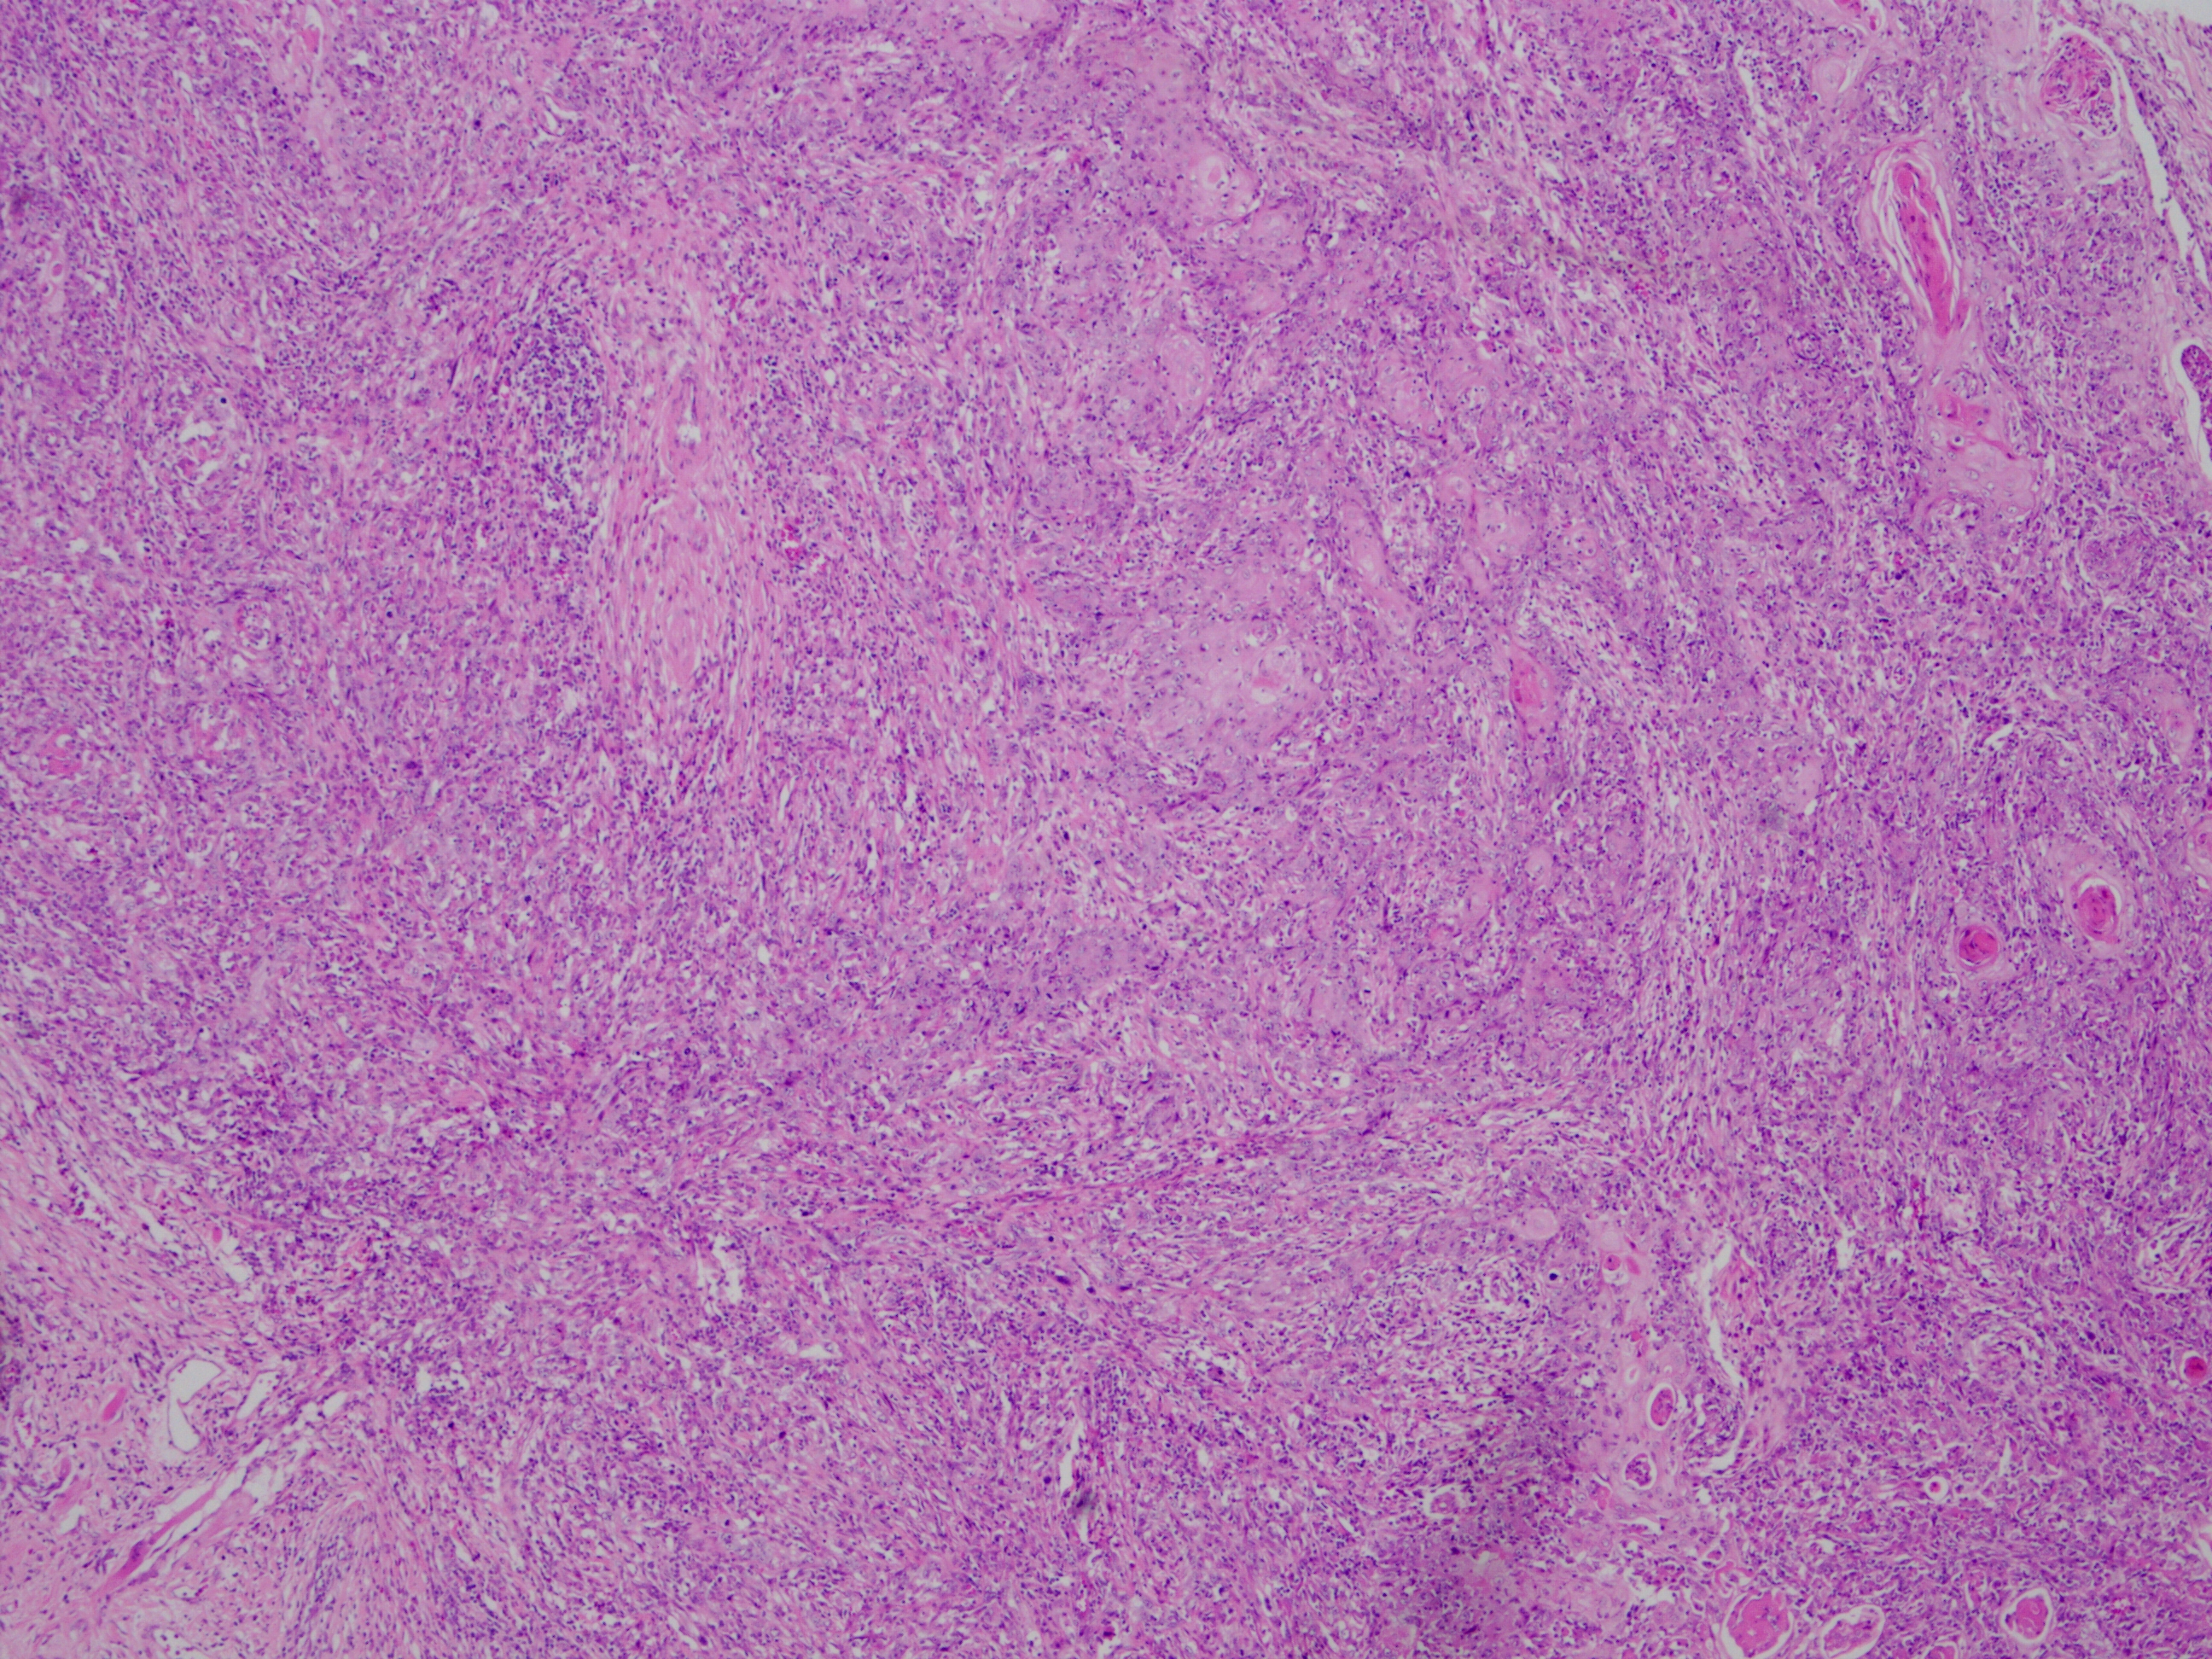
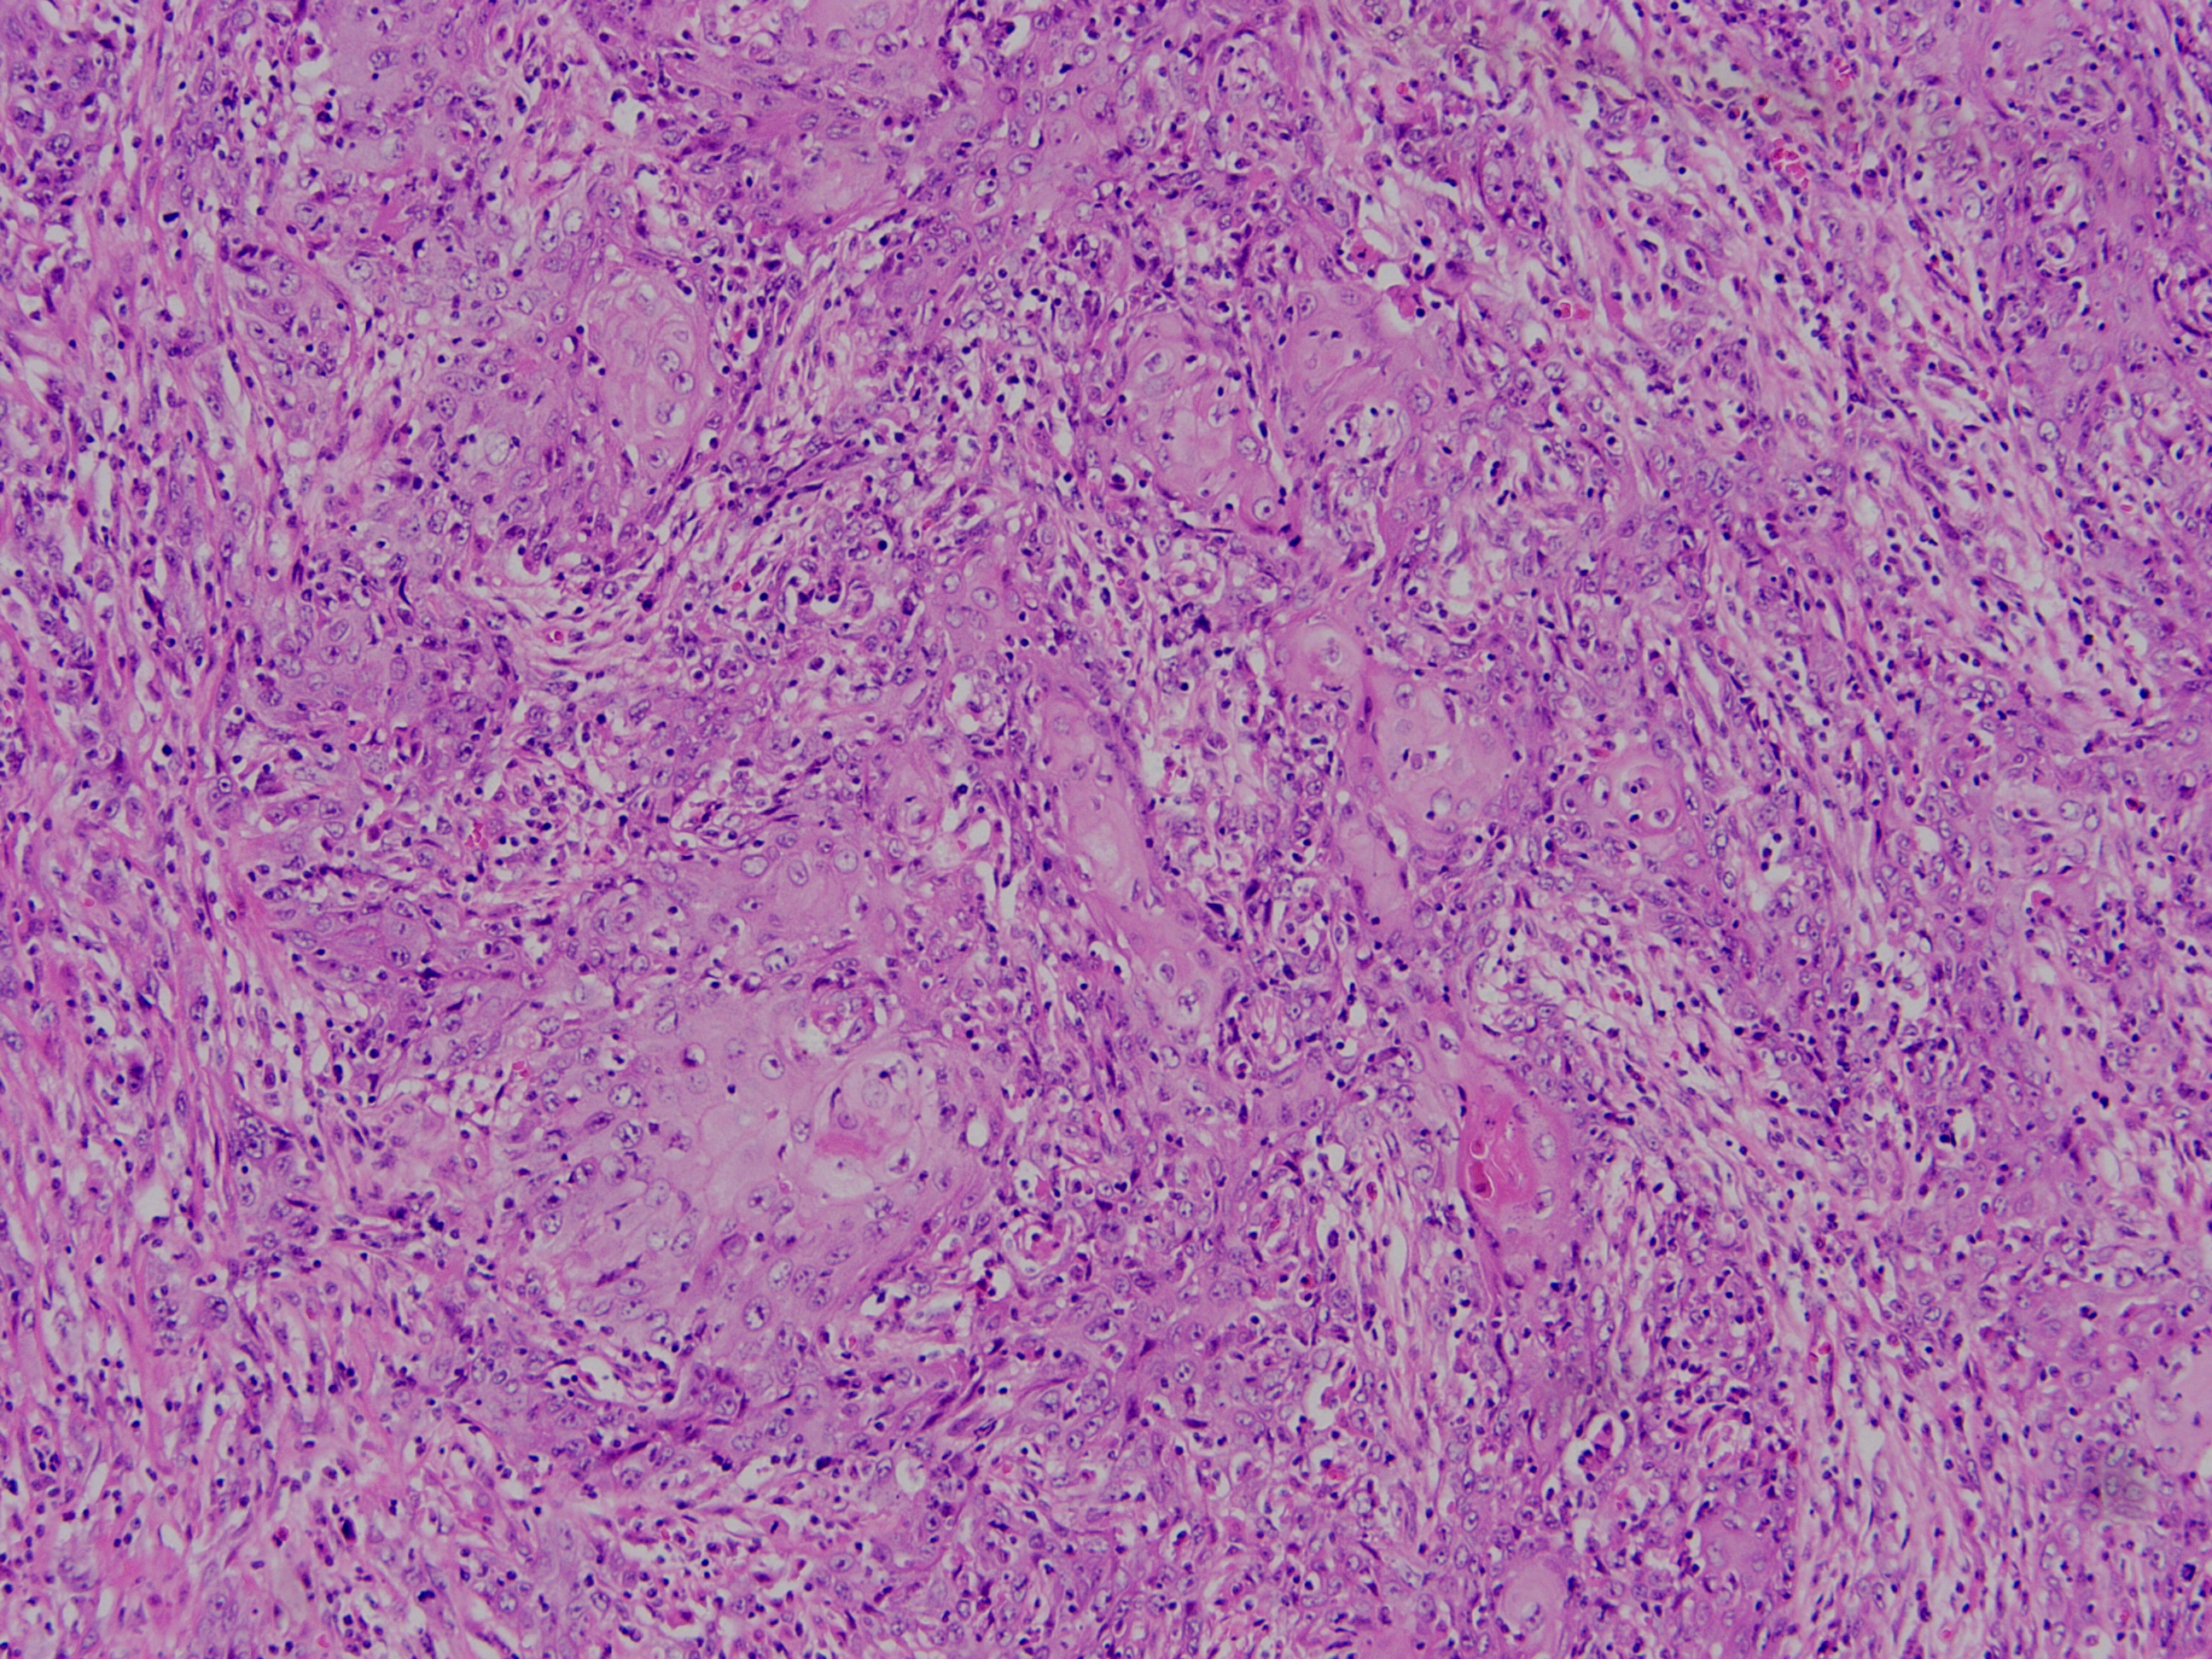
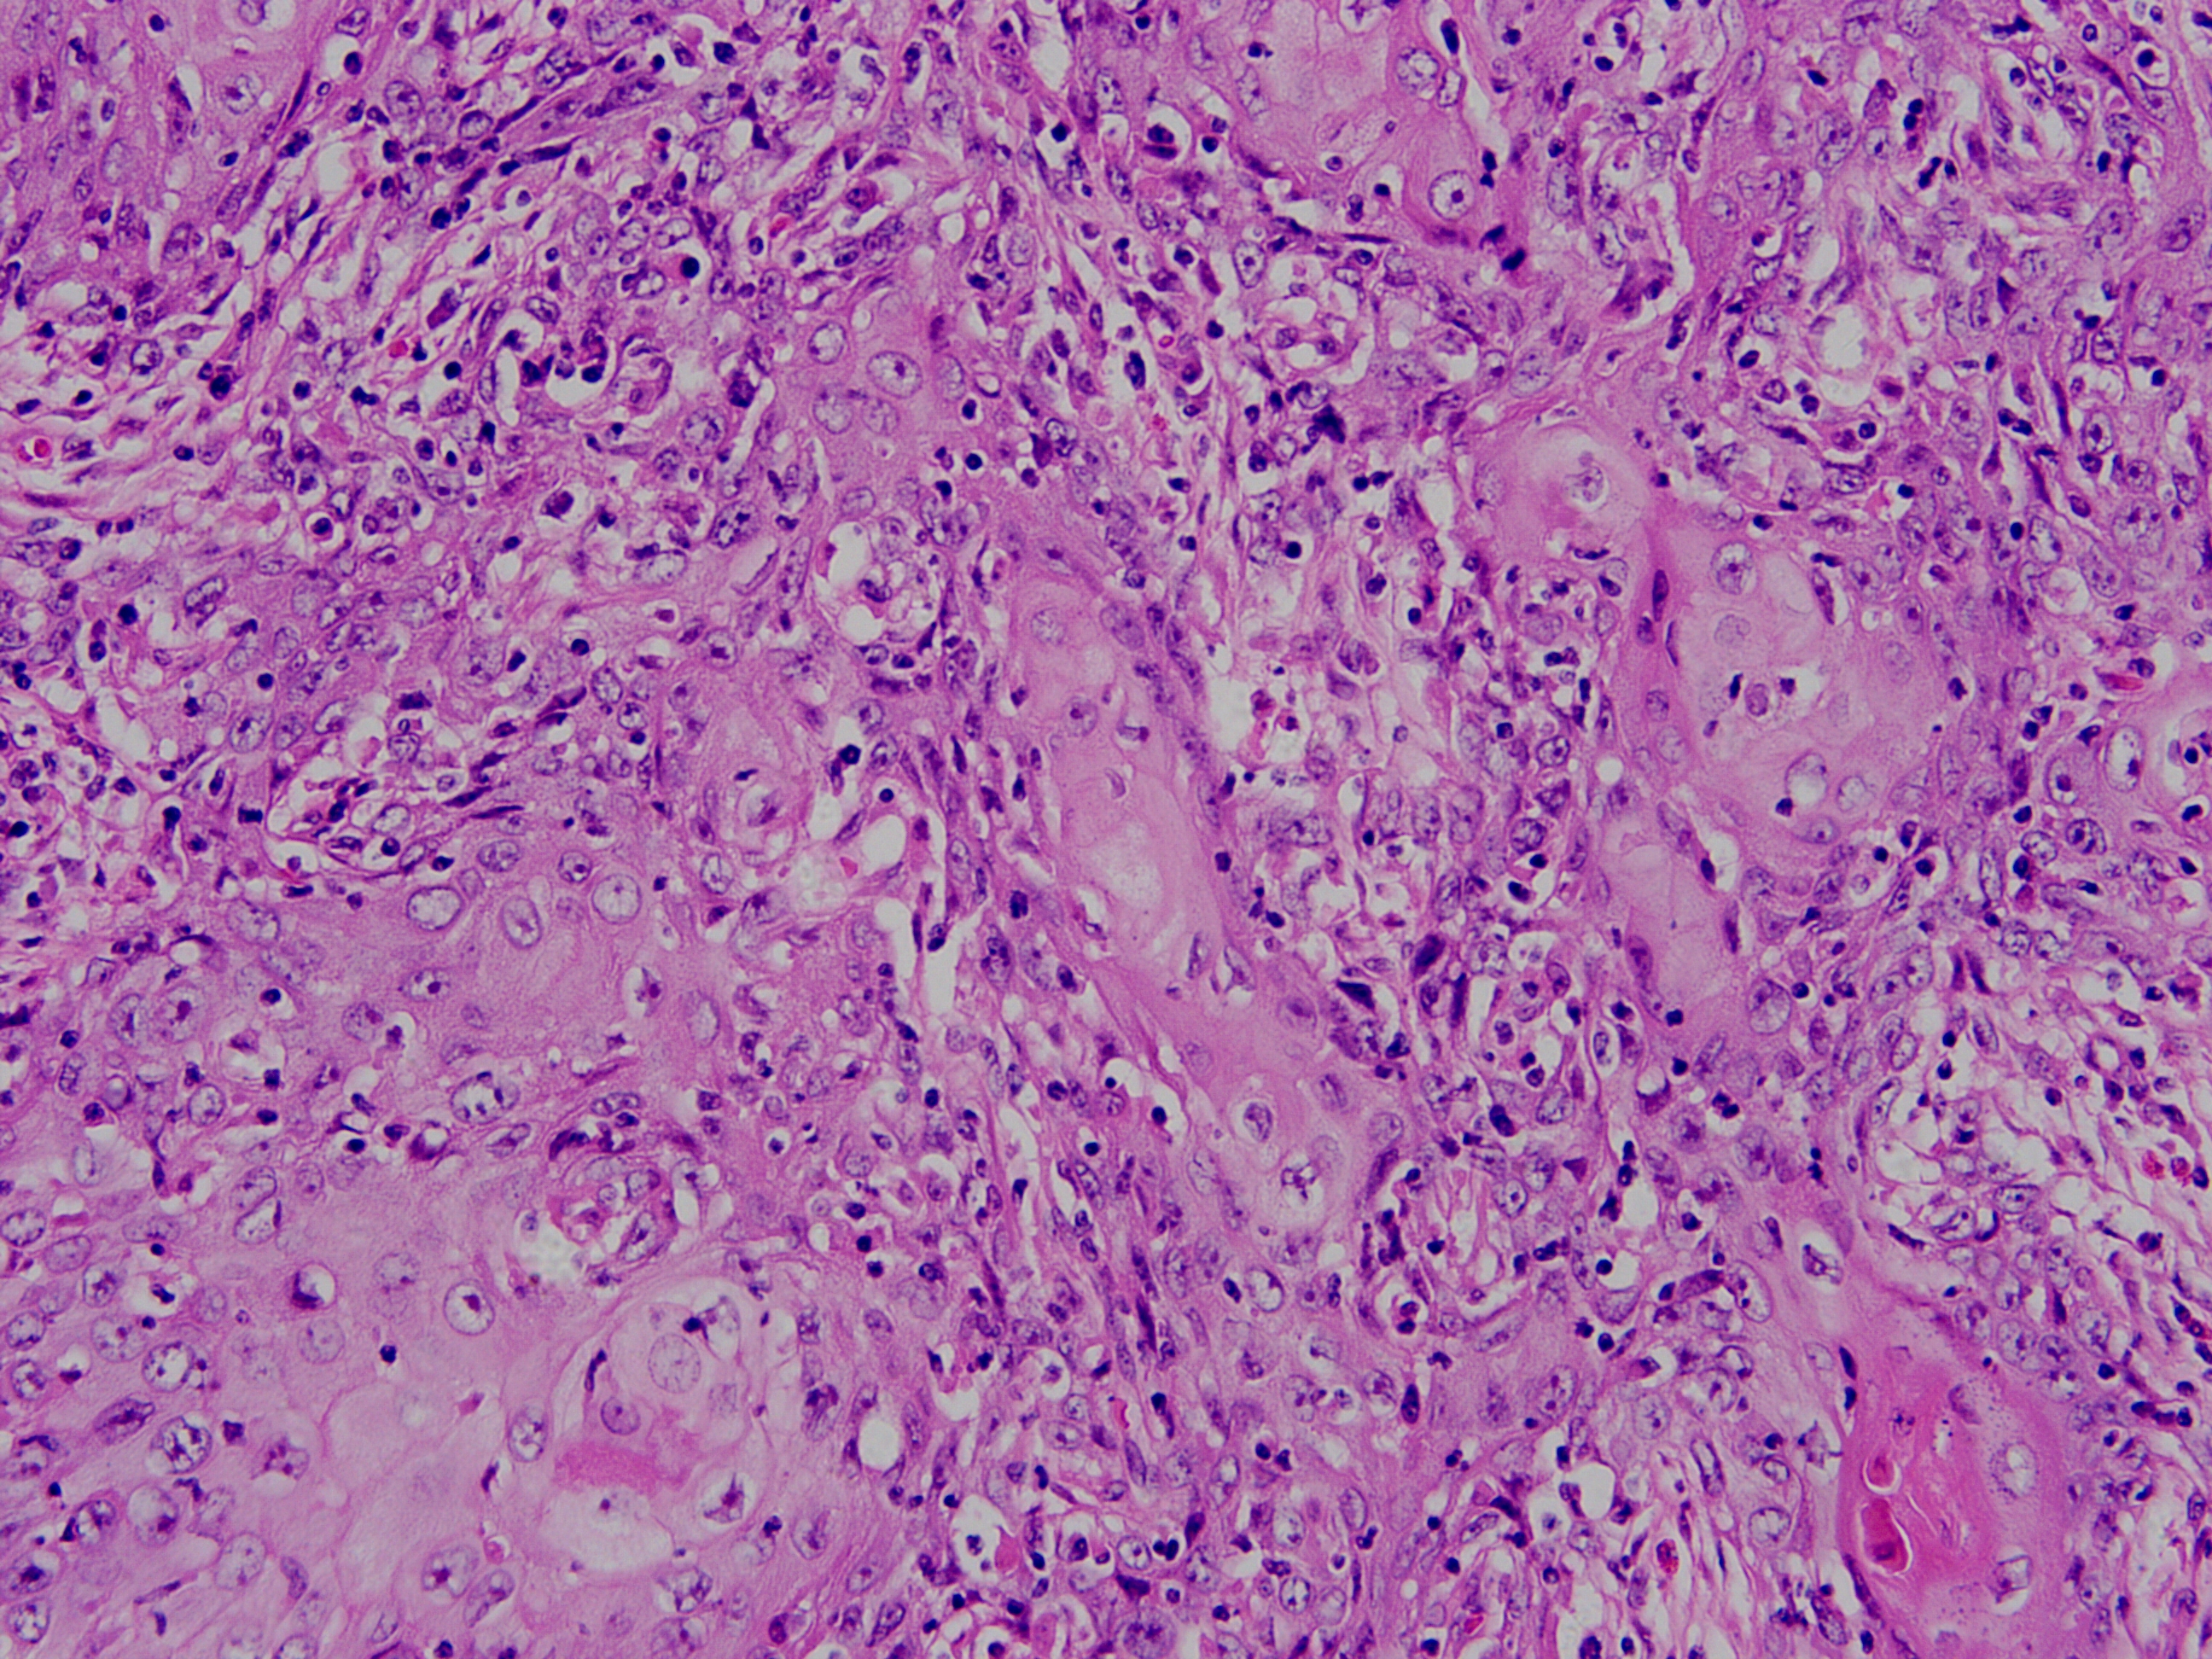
Hematoxylin and eosin section from the oral cavity or oropharynx, with the center of the lesion photographed through the microscope at ×40, ×100 and ×200, in that order.
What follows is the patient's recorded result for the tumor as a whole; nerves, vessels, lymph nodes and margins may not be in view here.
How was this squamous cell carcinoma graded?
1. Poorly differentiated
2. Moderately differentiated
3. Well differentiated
Moderately differentiated (option 2).
The record notes perineural invasion. No evidence of vascular invasion or lymph node metastasis is recorded. The record gives the surgical margin as clear of tumor.